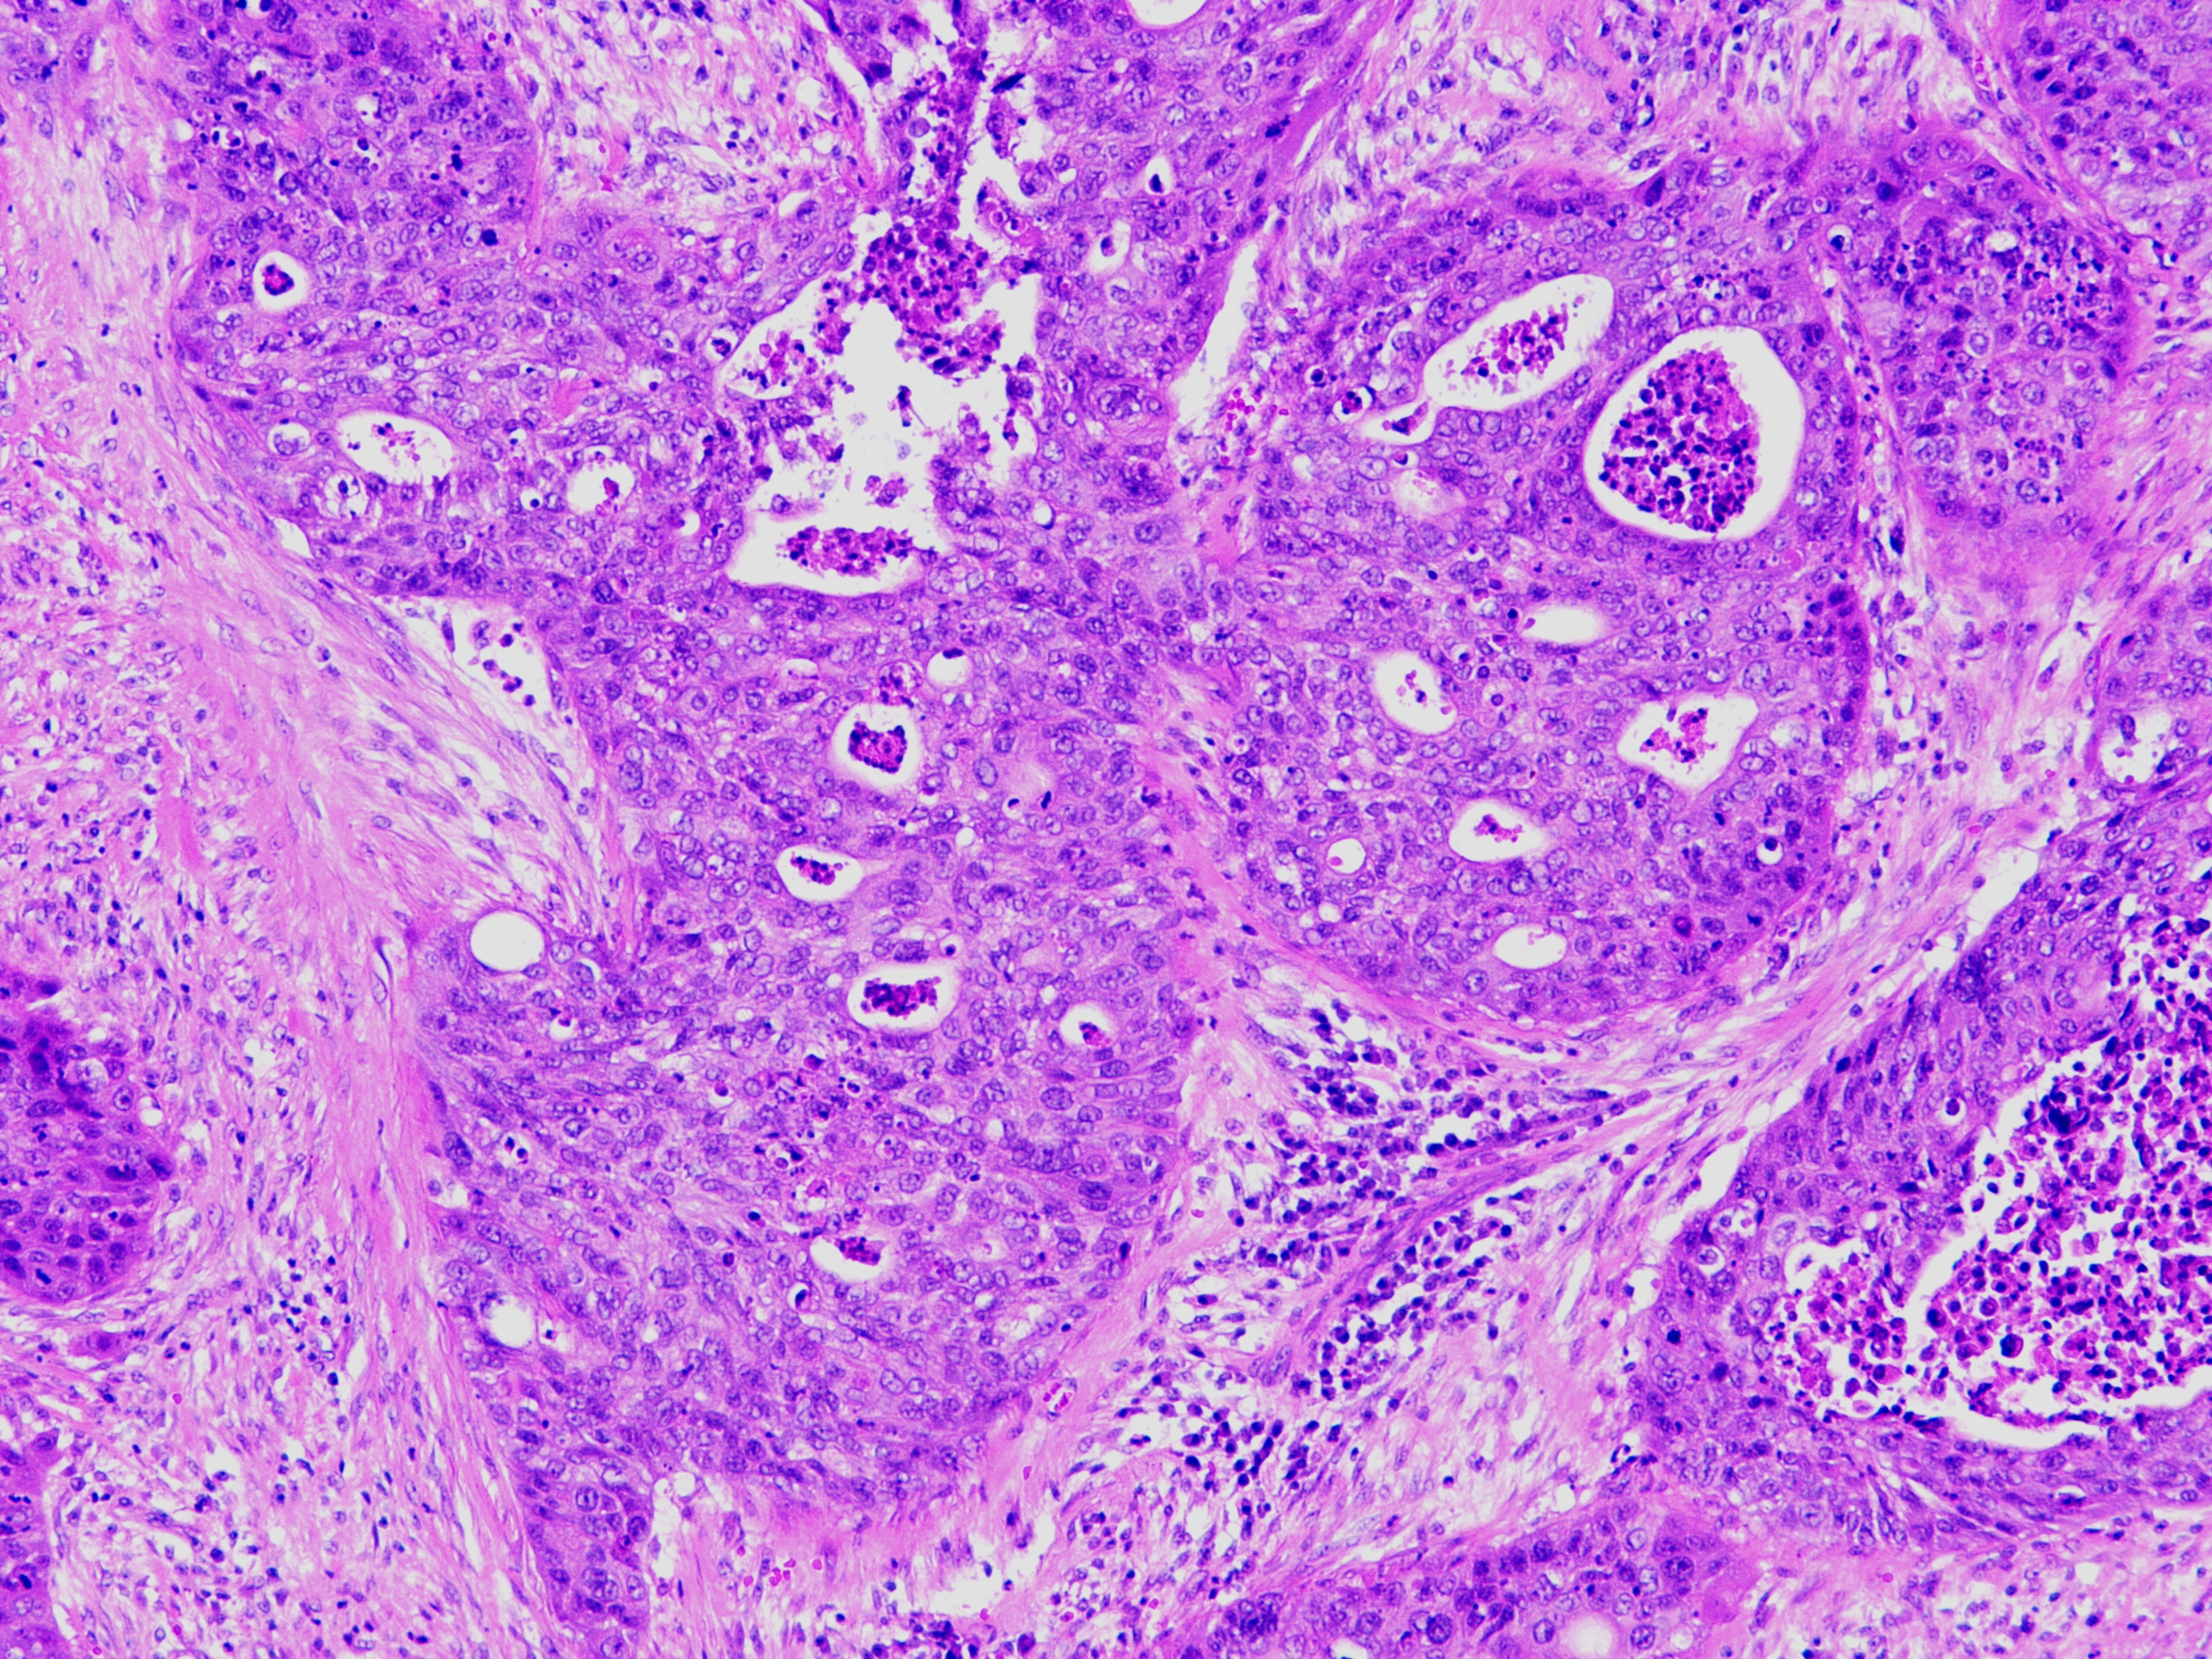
Above: total magnification 100×.
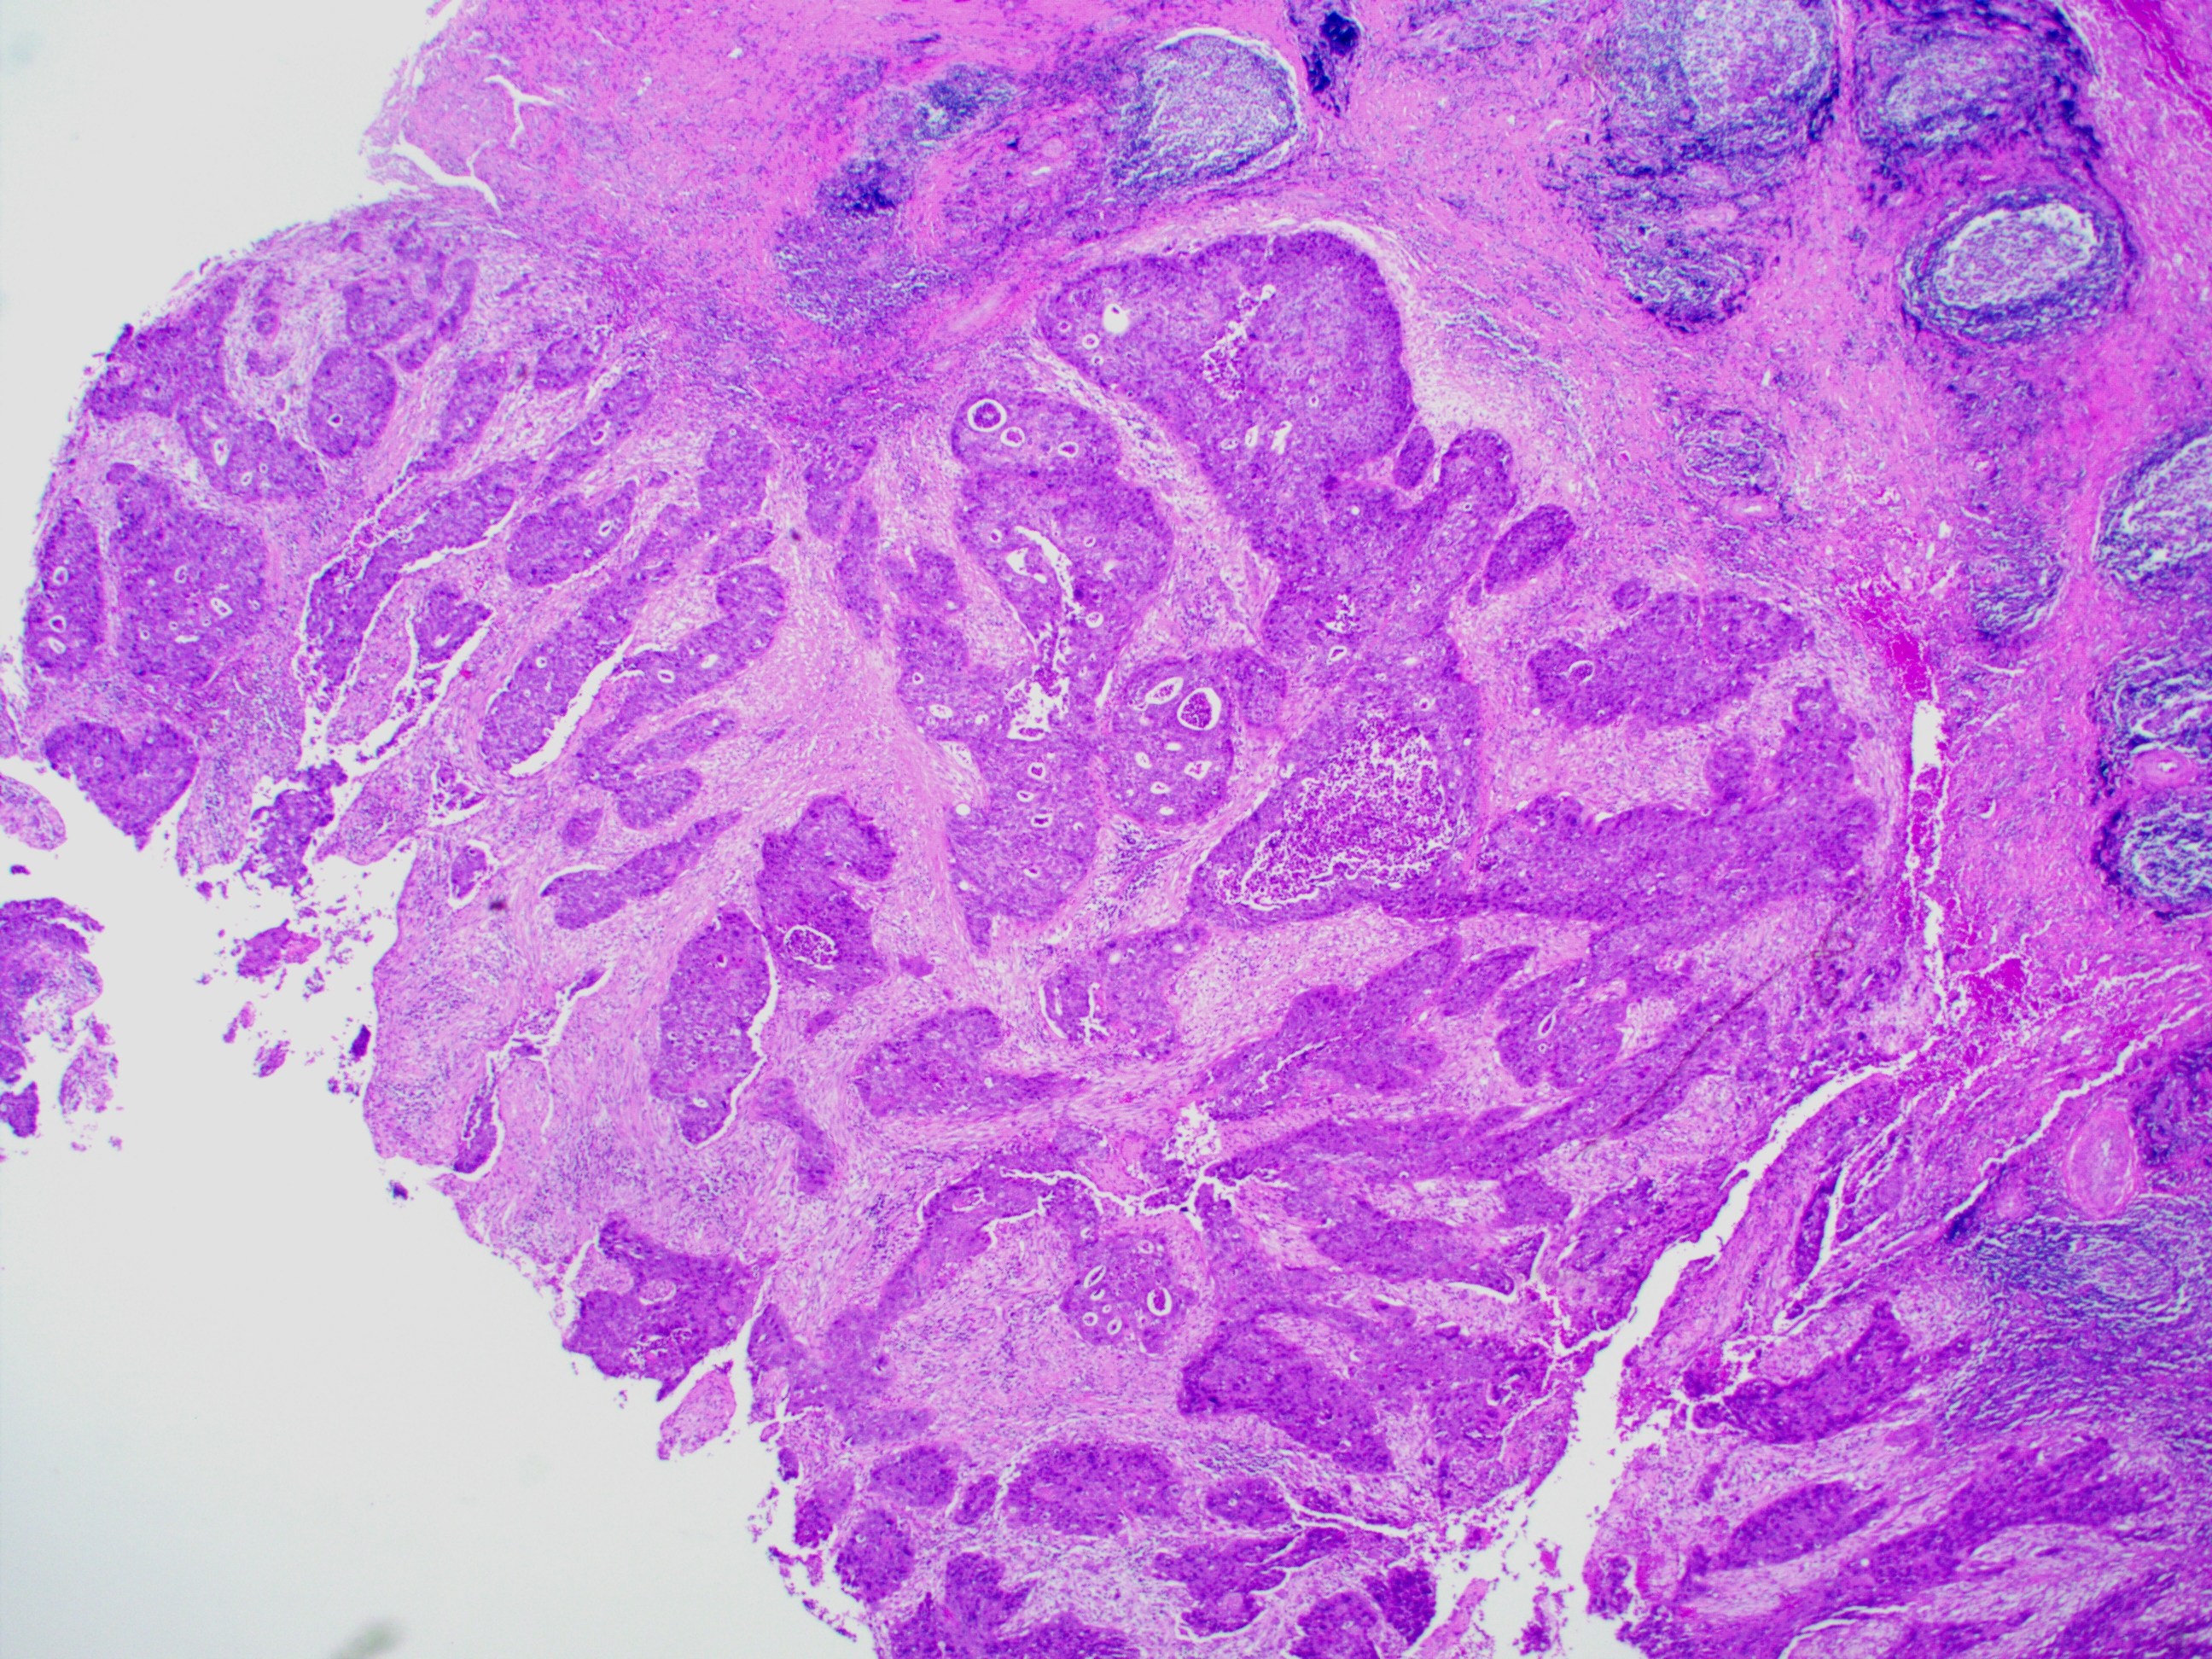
Above: total magnification 20×.
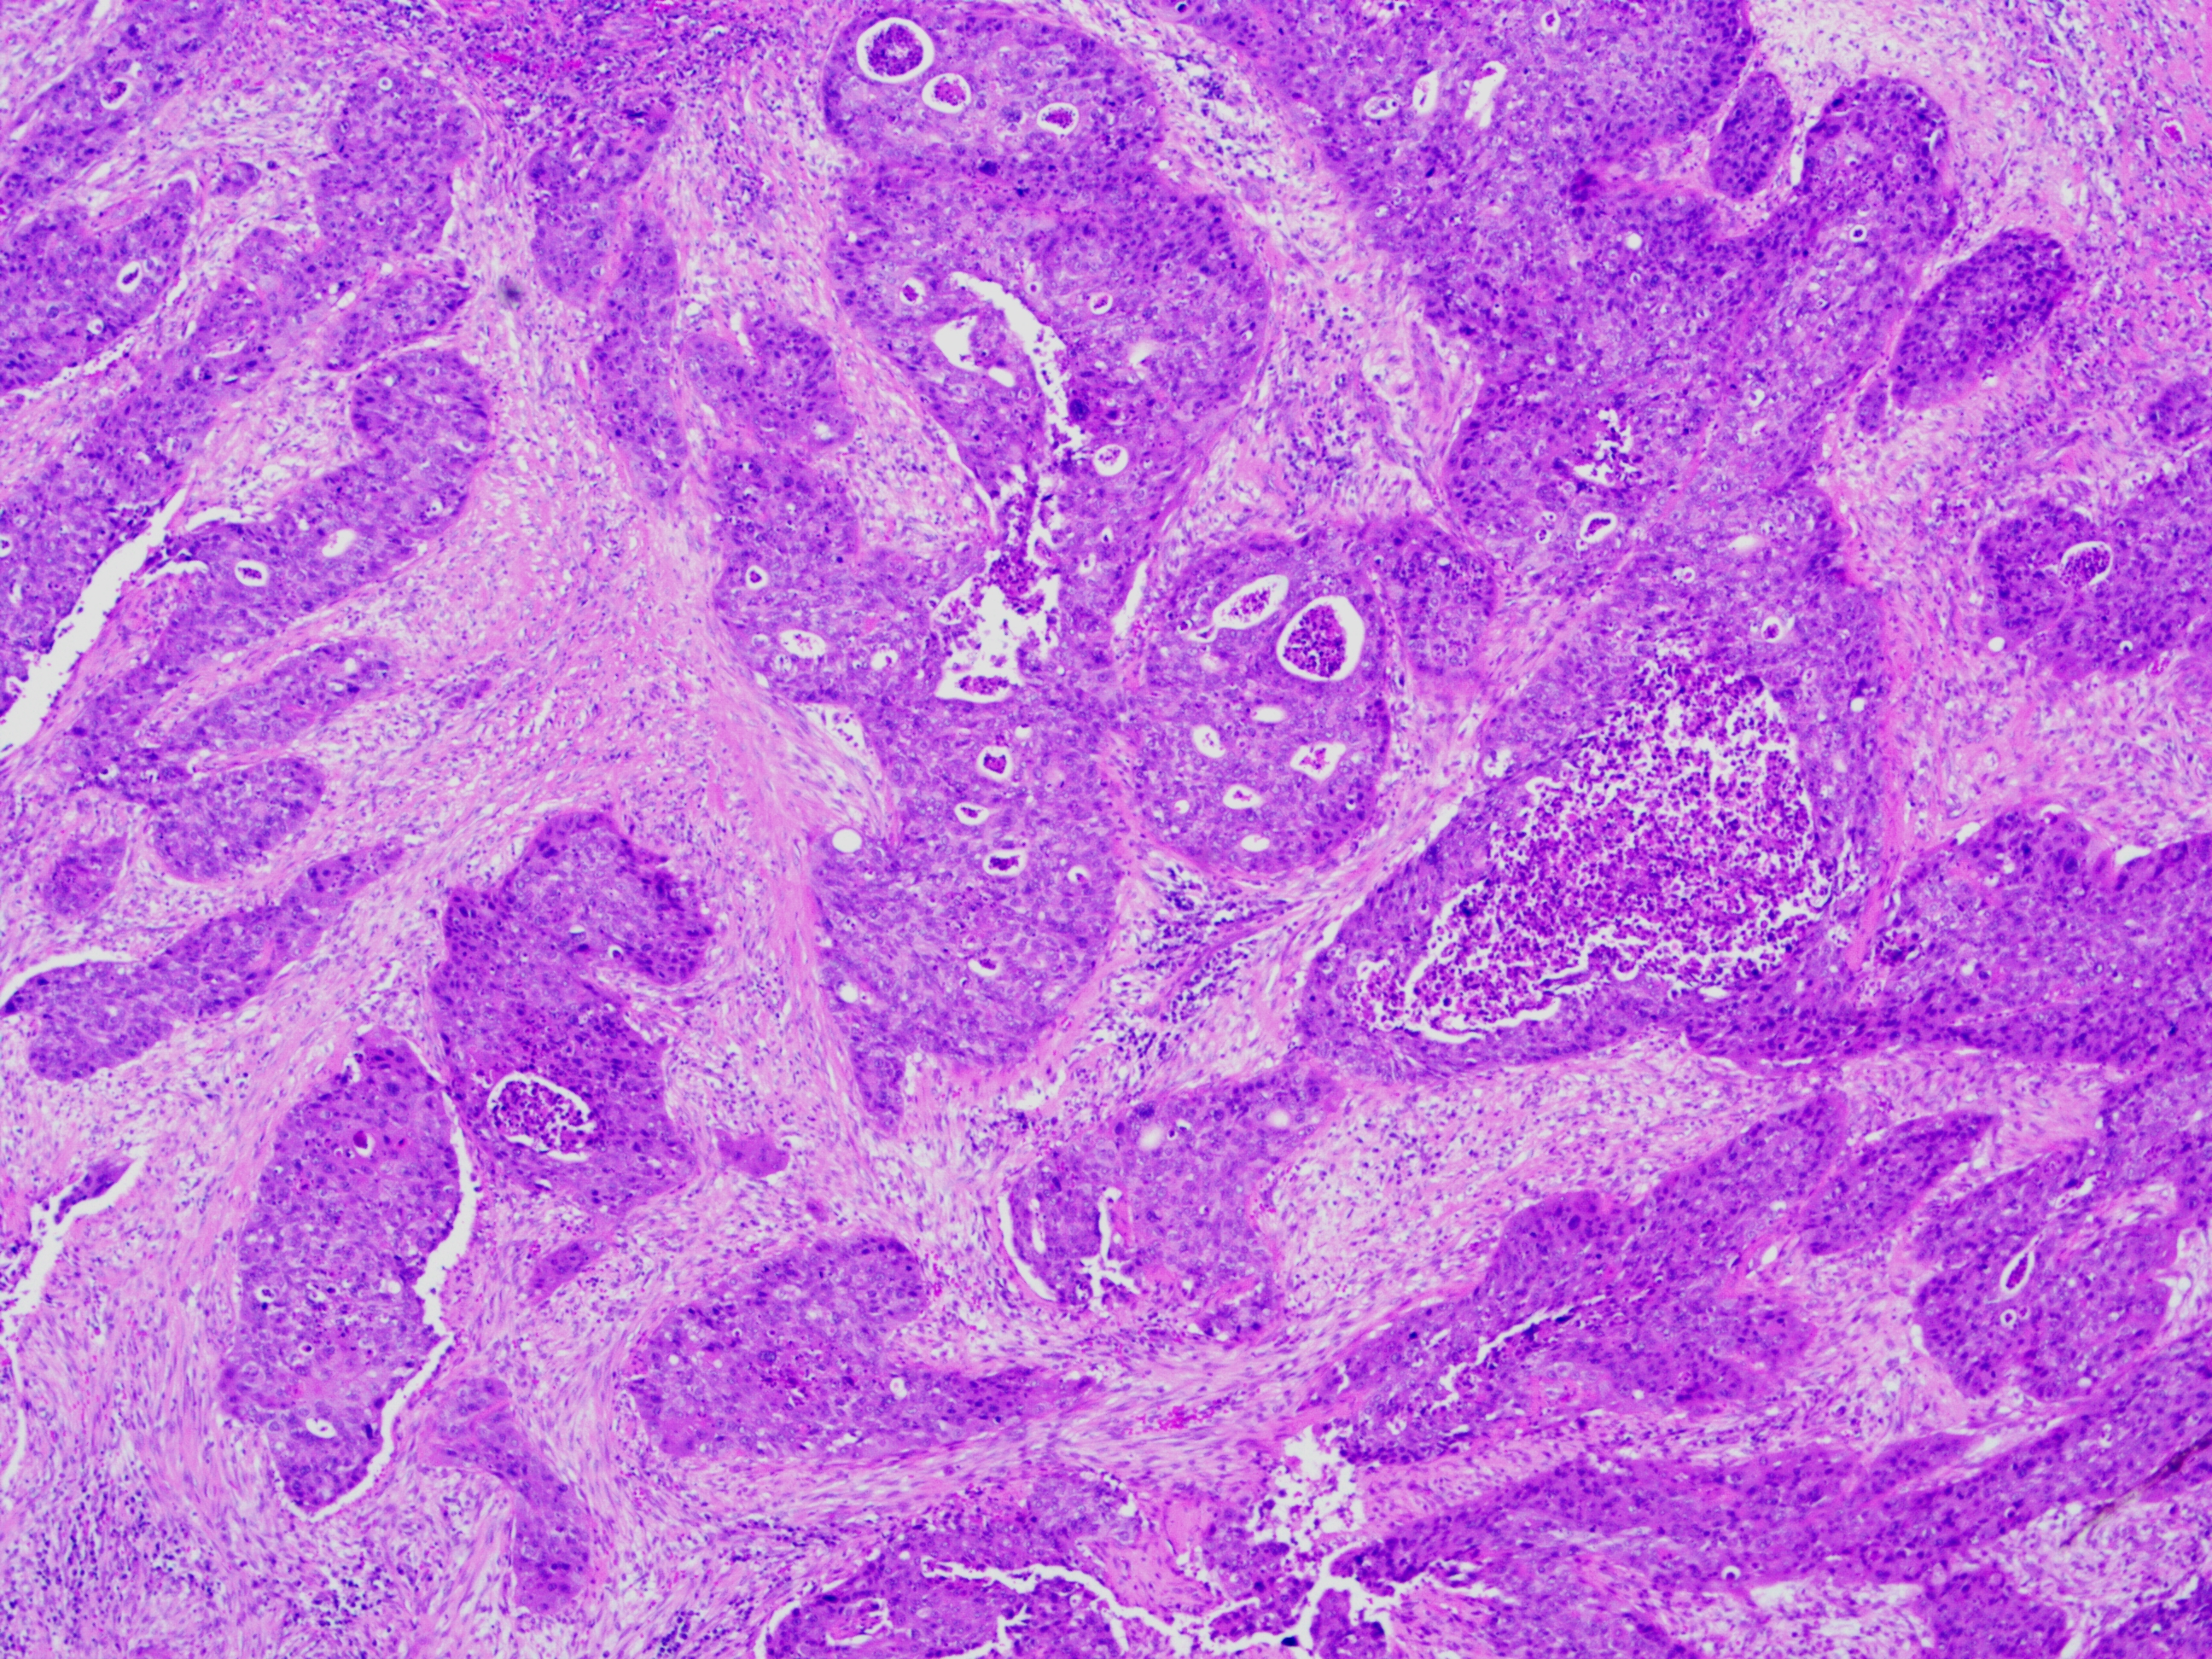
Above: total magnification 40×.
Paraffin section from the gingiva or jaw, H&E: three microscope photos from the core of the tumor.
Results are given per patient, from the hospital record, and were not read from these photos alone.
Diagnosis: oral squamous cell carcinoma
Histologic grade: poorly differentiated
Vascular invasion: none recorded
Perineural invasion (PNI): none recorded
Metastasis to head and neck lymph nodes: none recorded
Surgical margin: negative